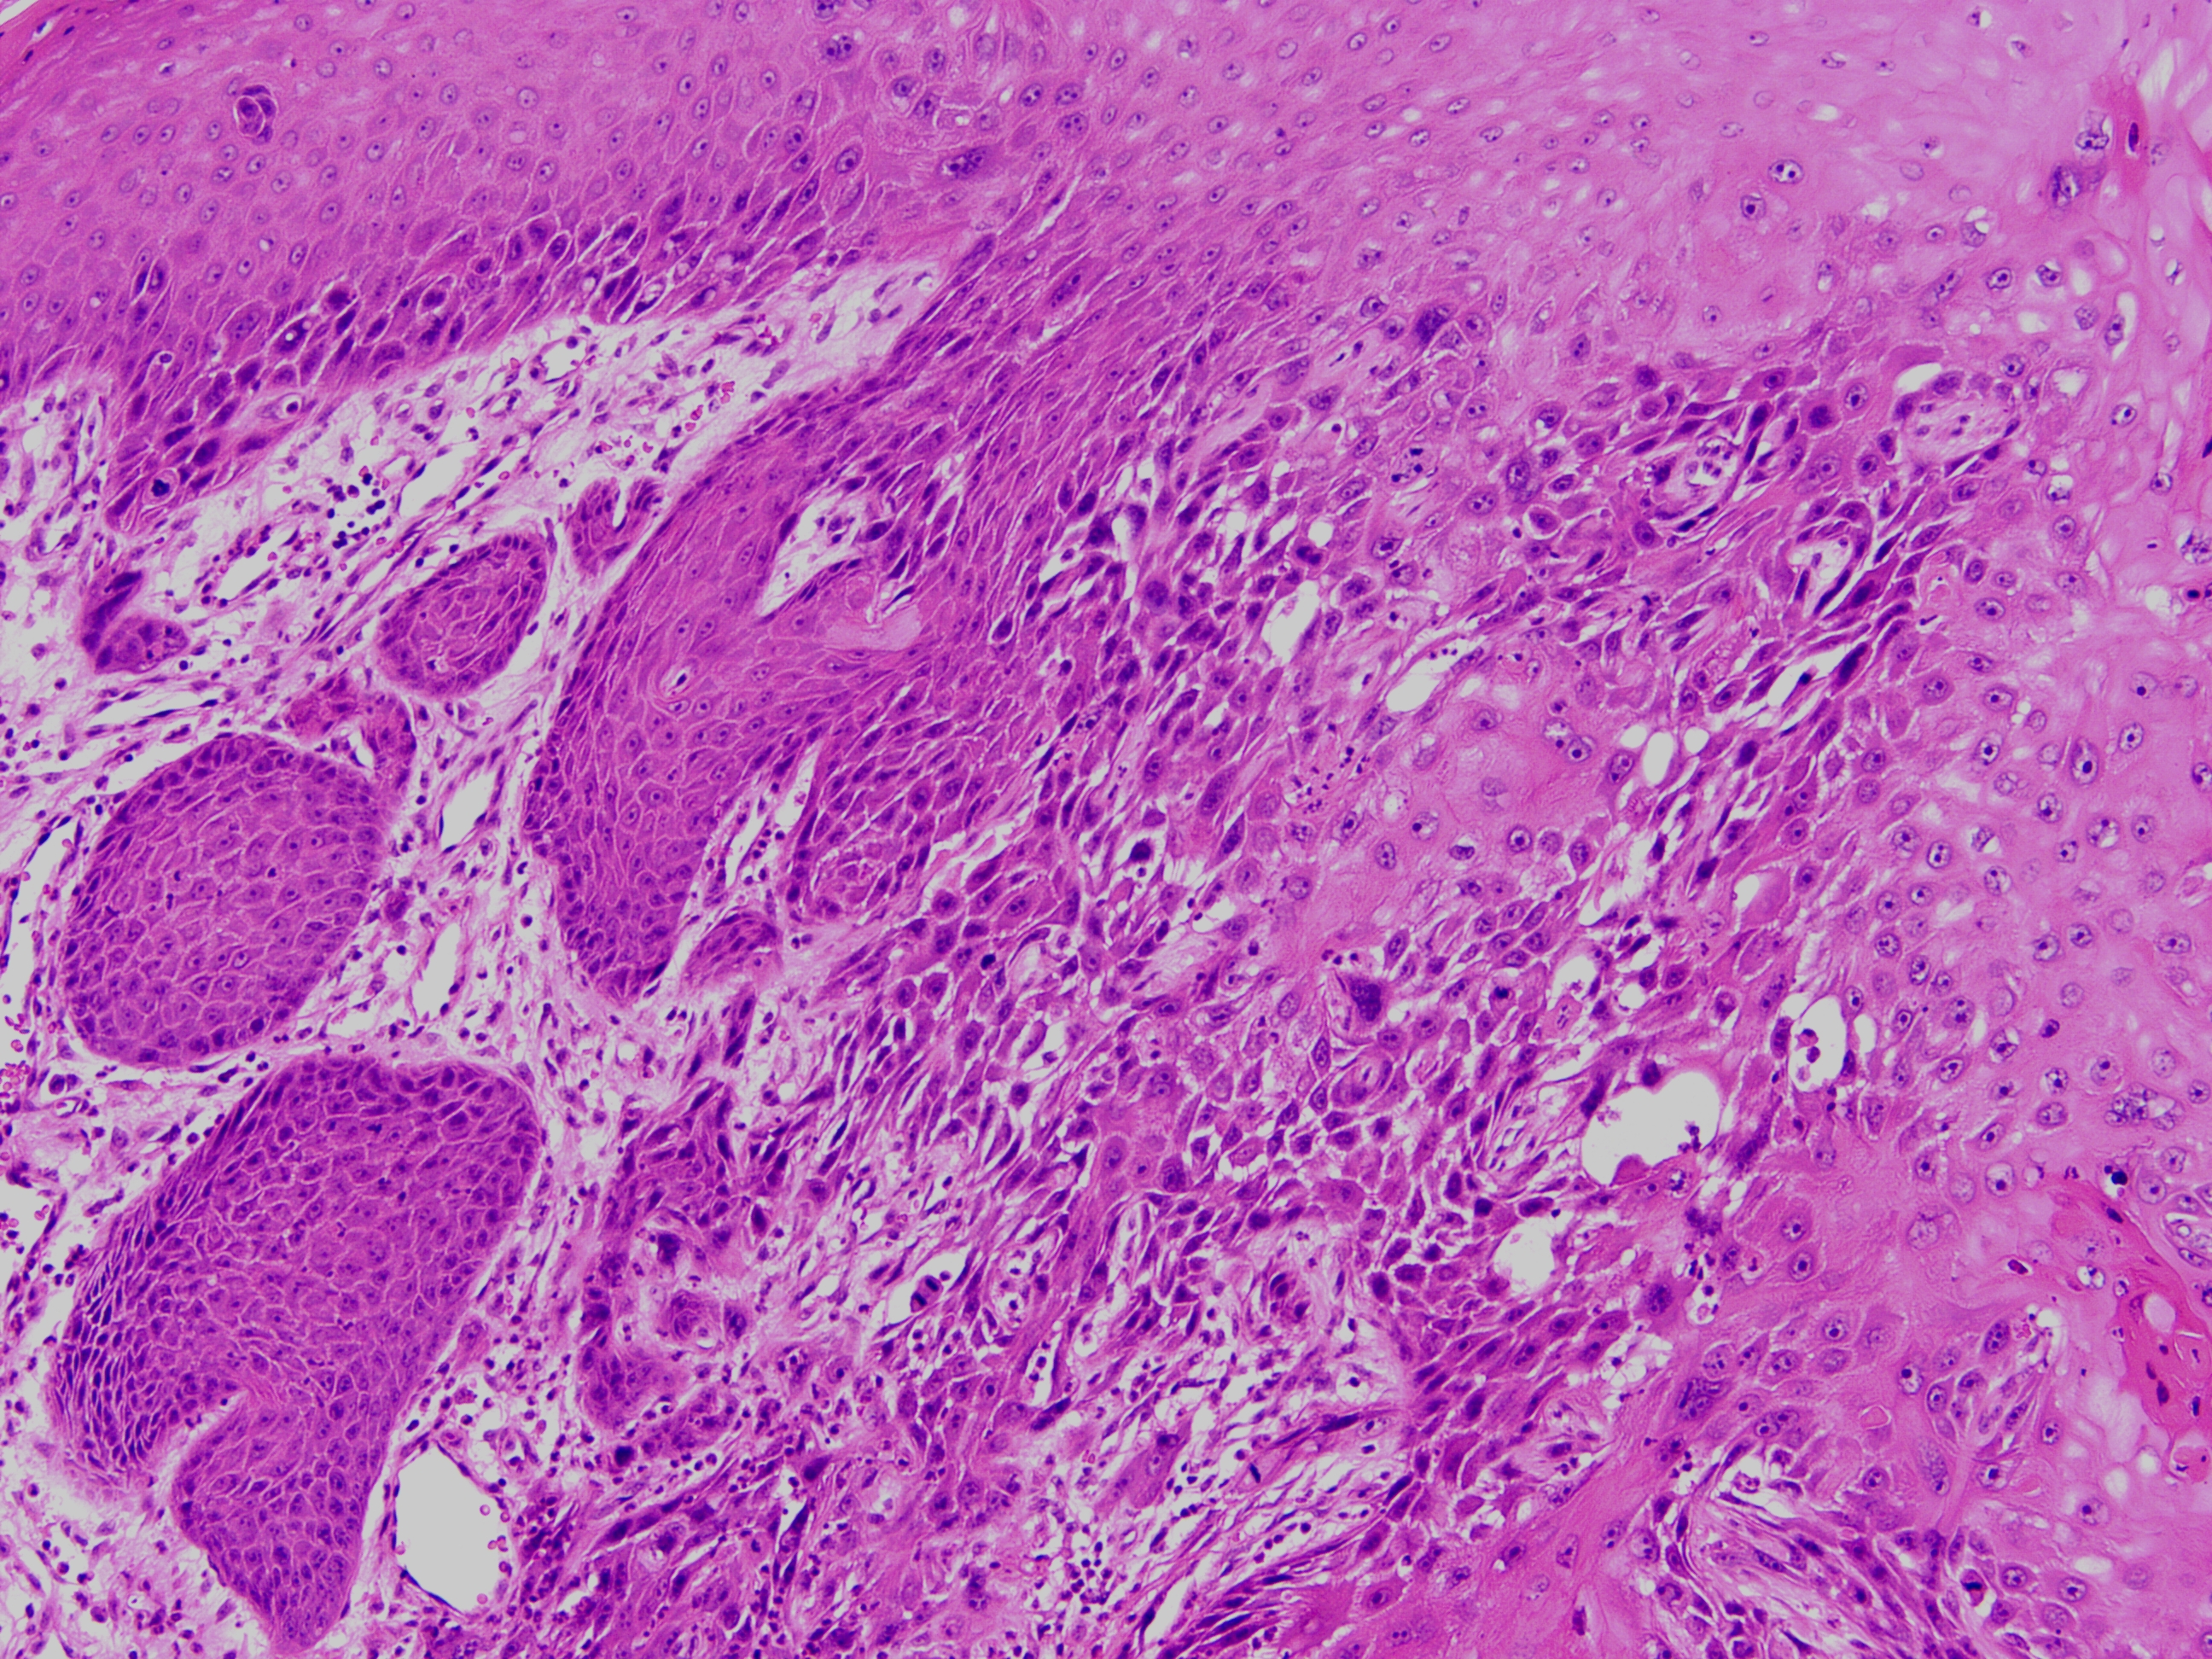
View 1: 10× objective.
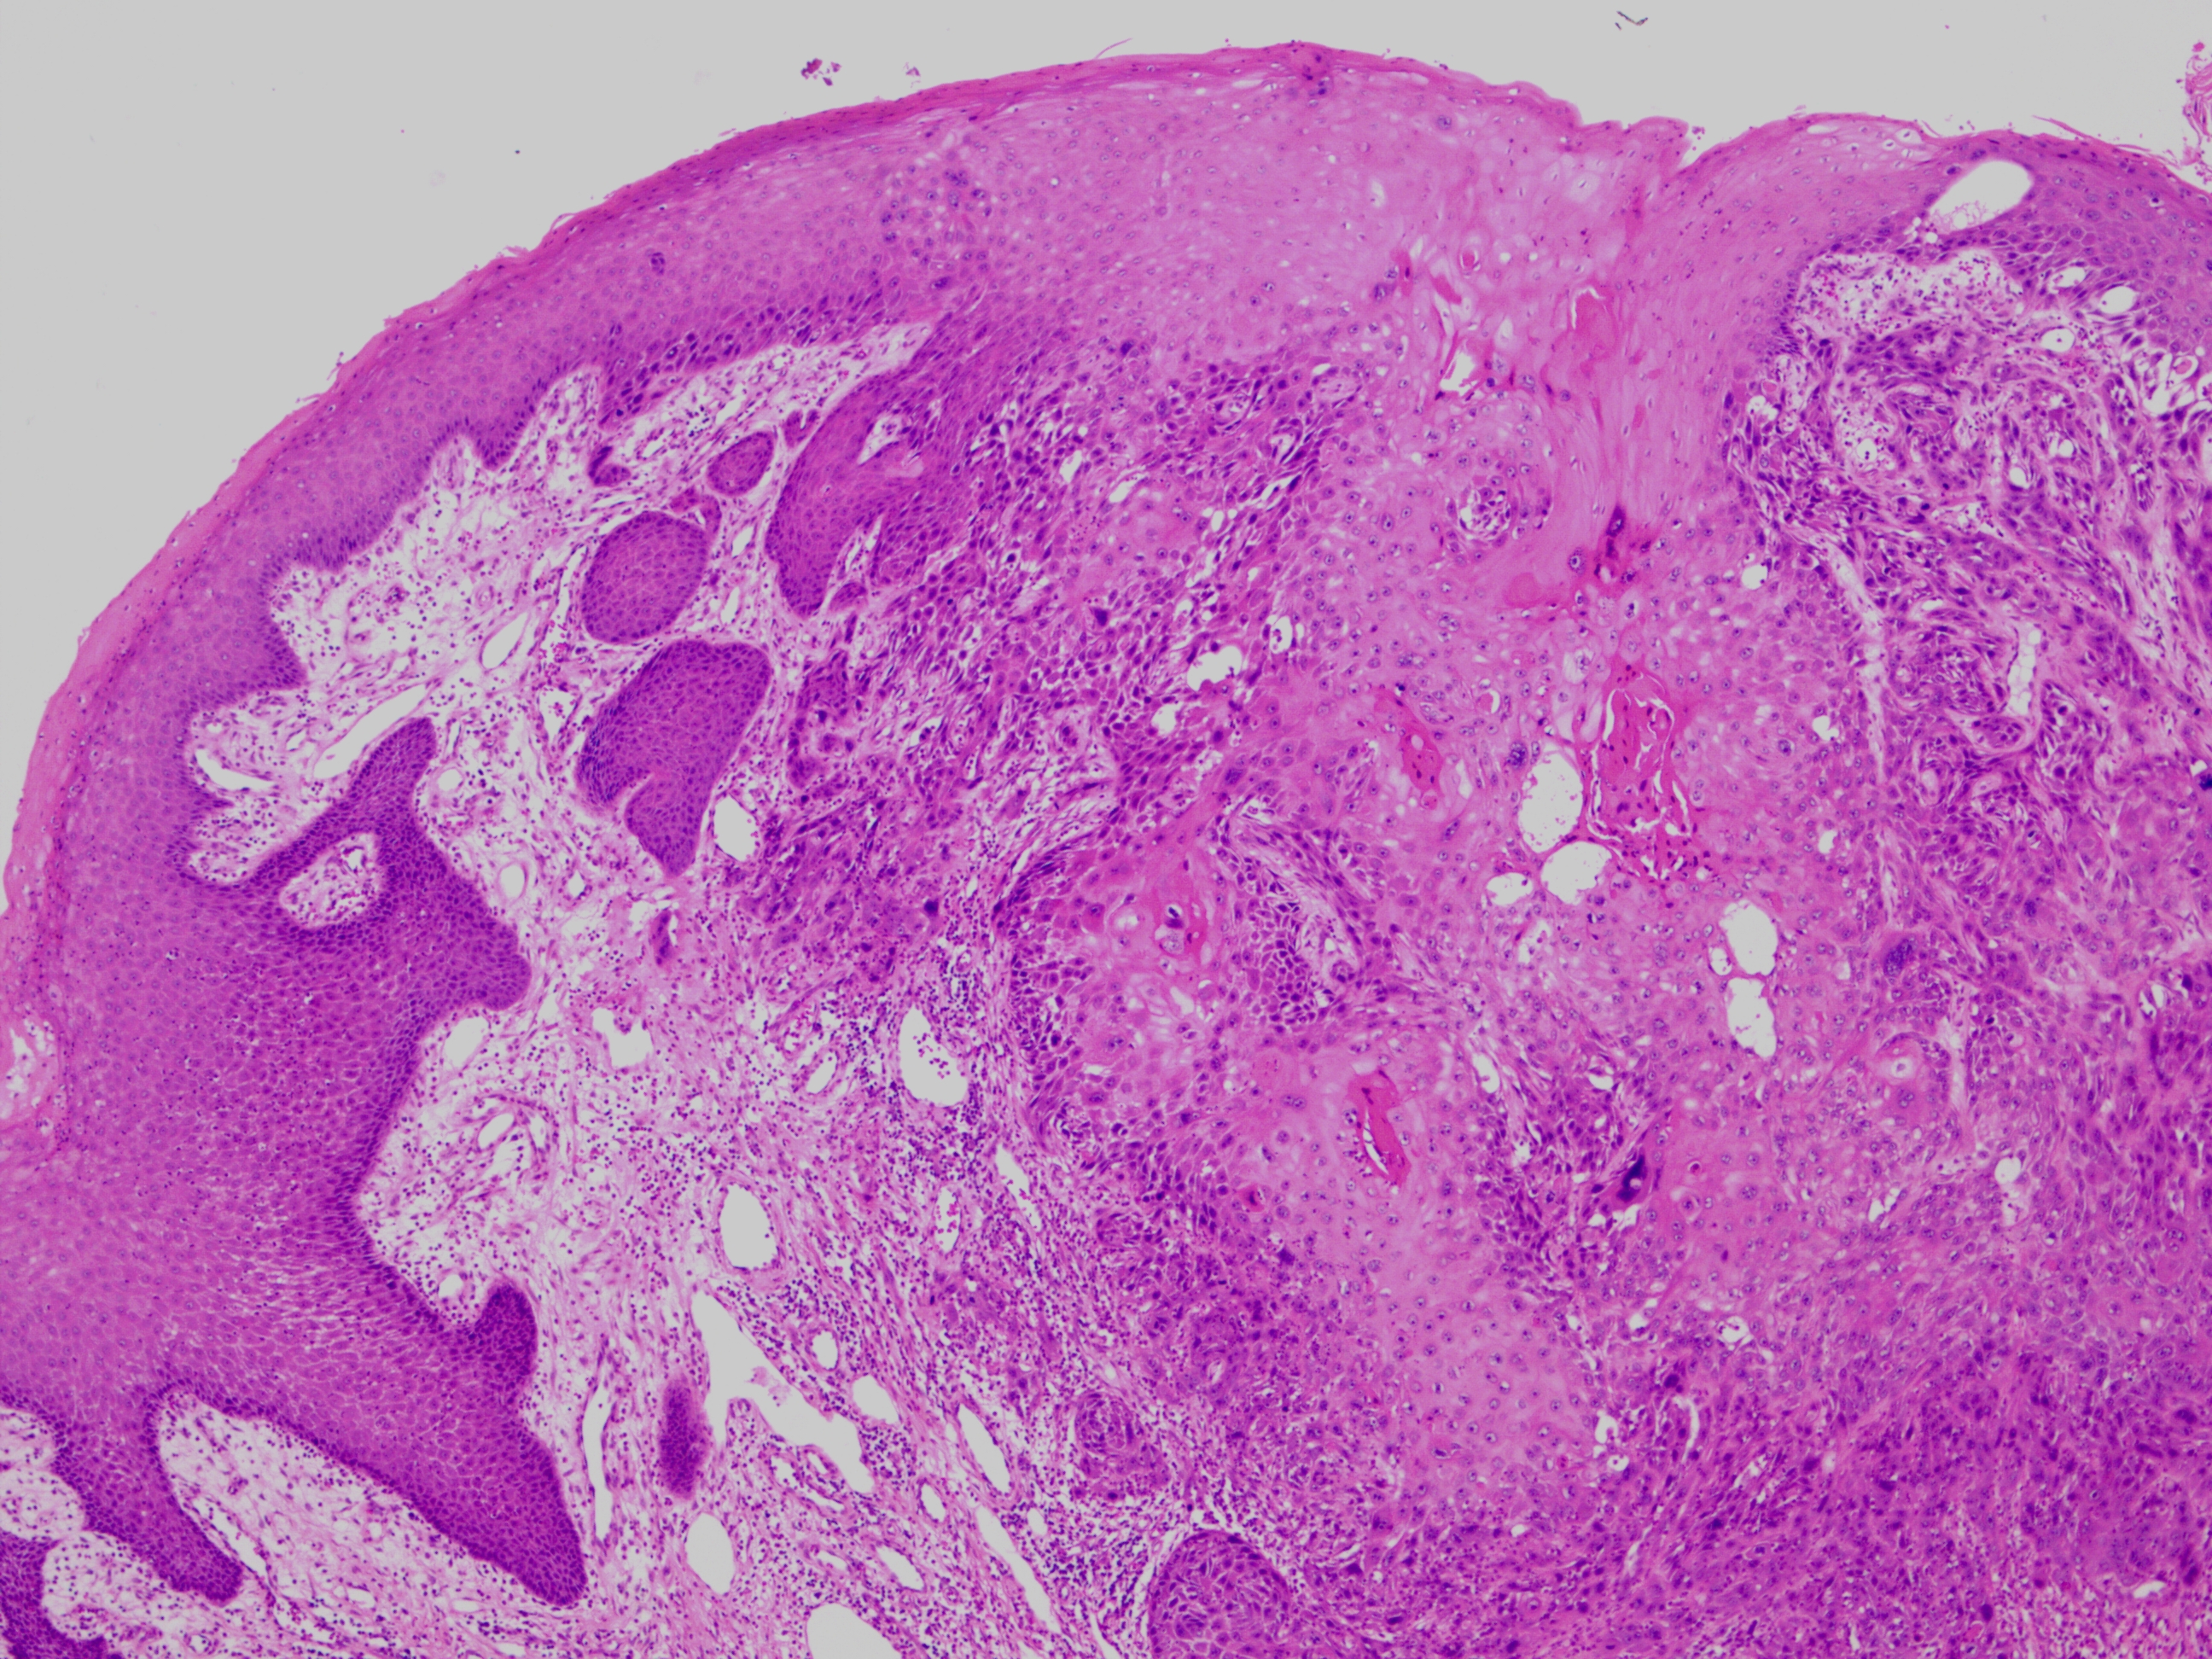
View 2: 4× objective.
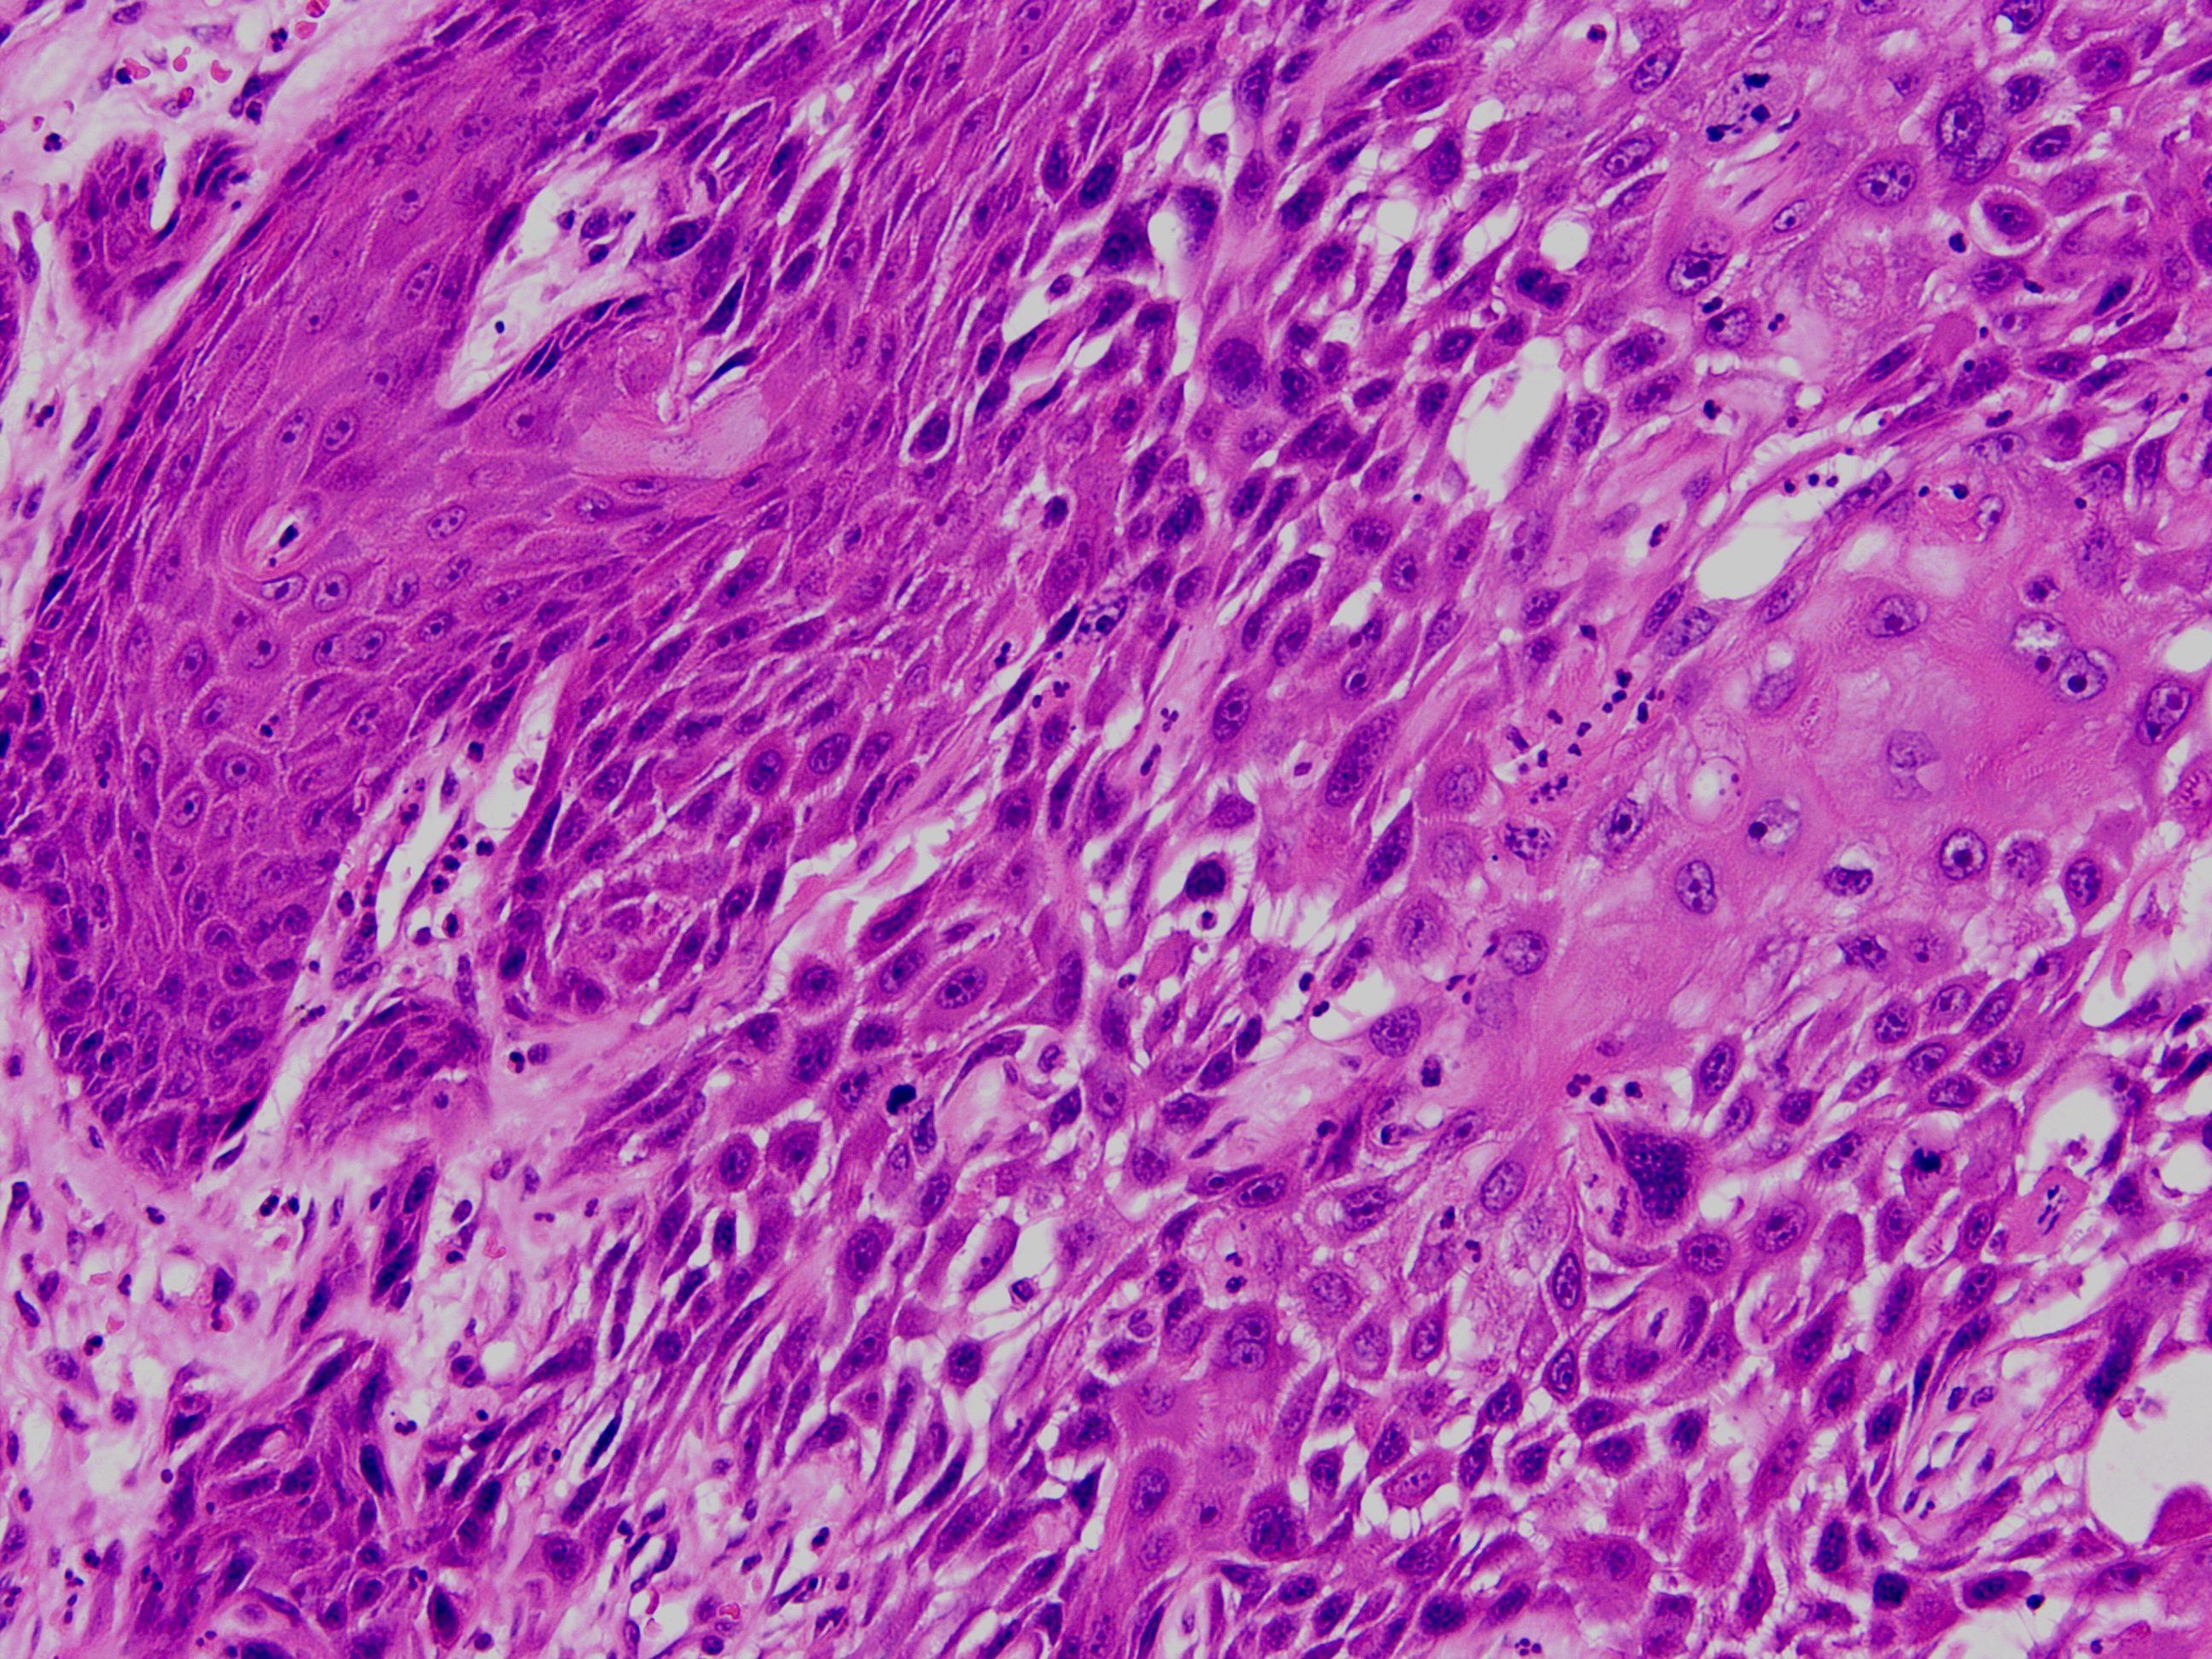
View 3: 20× objective.
Hematoxylin and eosin section from the gingiva or jaw, with the lesion photographed through the microscope.
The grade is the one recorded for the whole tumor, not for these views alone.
Pathology gave a diagnosis of moderately differentiated squamous cell carcinoma of the gingiva or jaw.